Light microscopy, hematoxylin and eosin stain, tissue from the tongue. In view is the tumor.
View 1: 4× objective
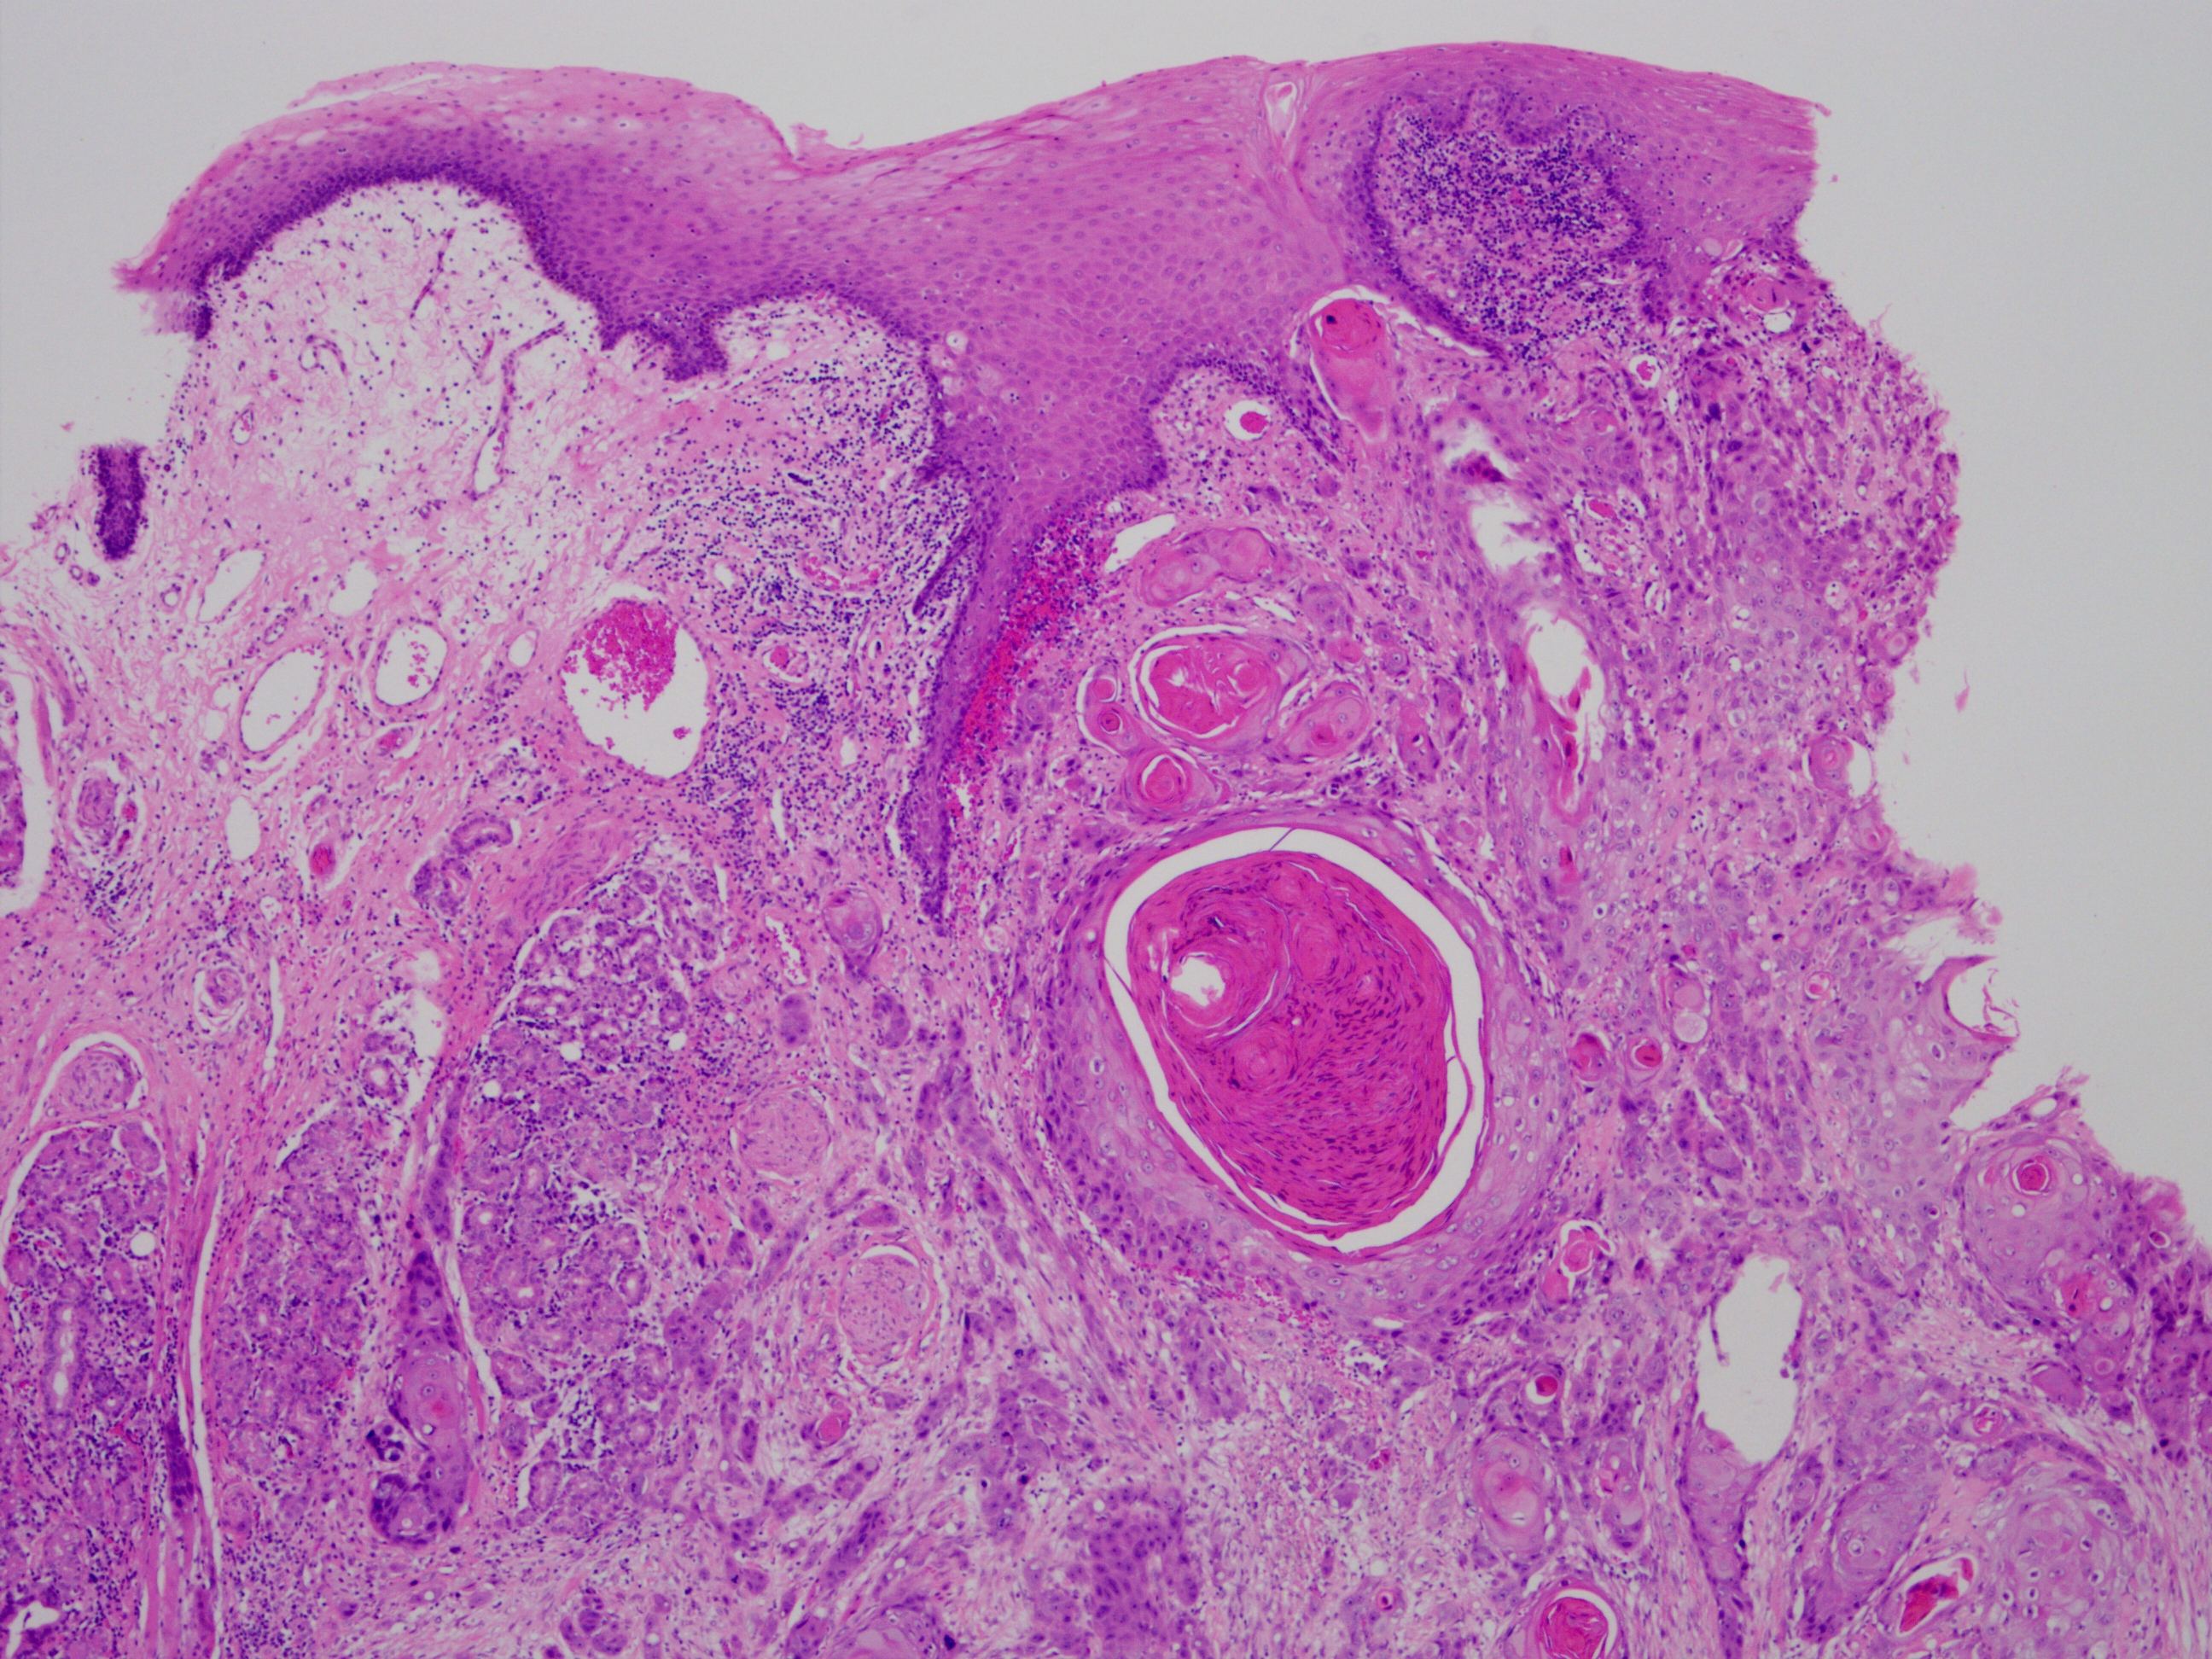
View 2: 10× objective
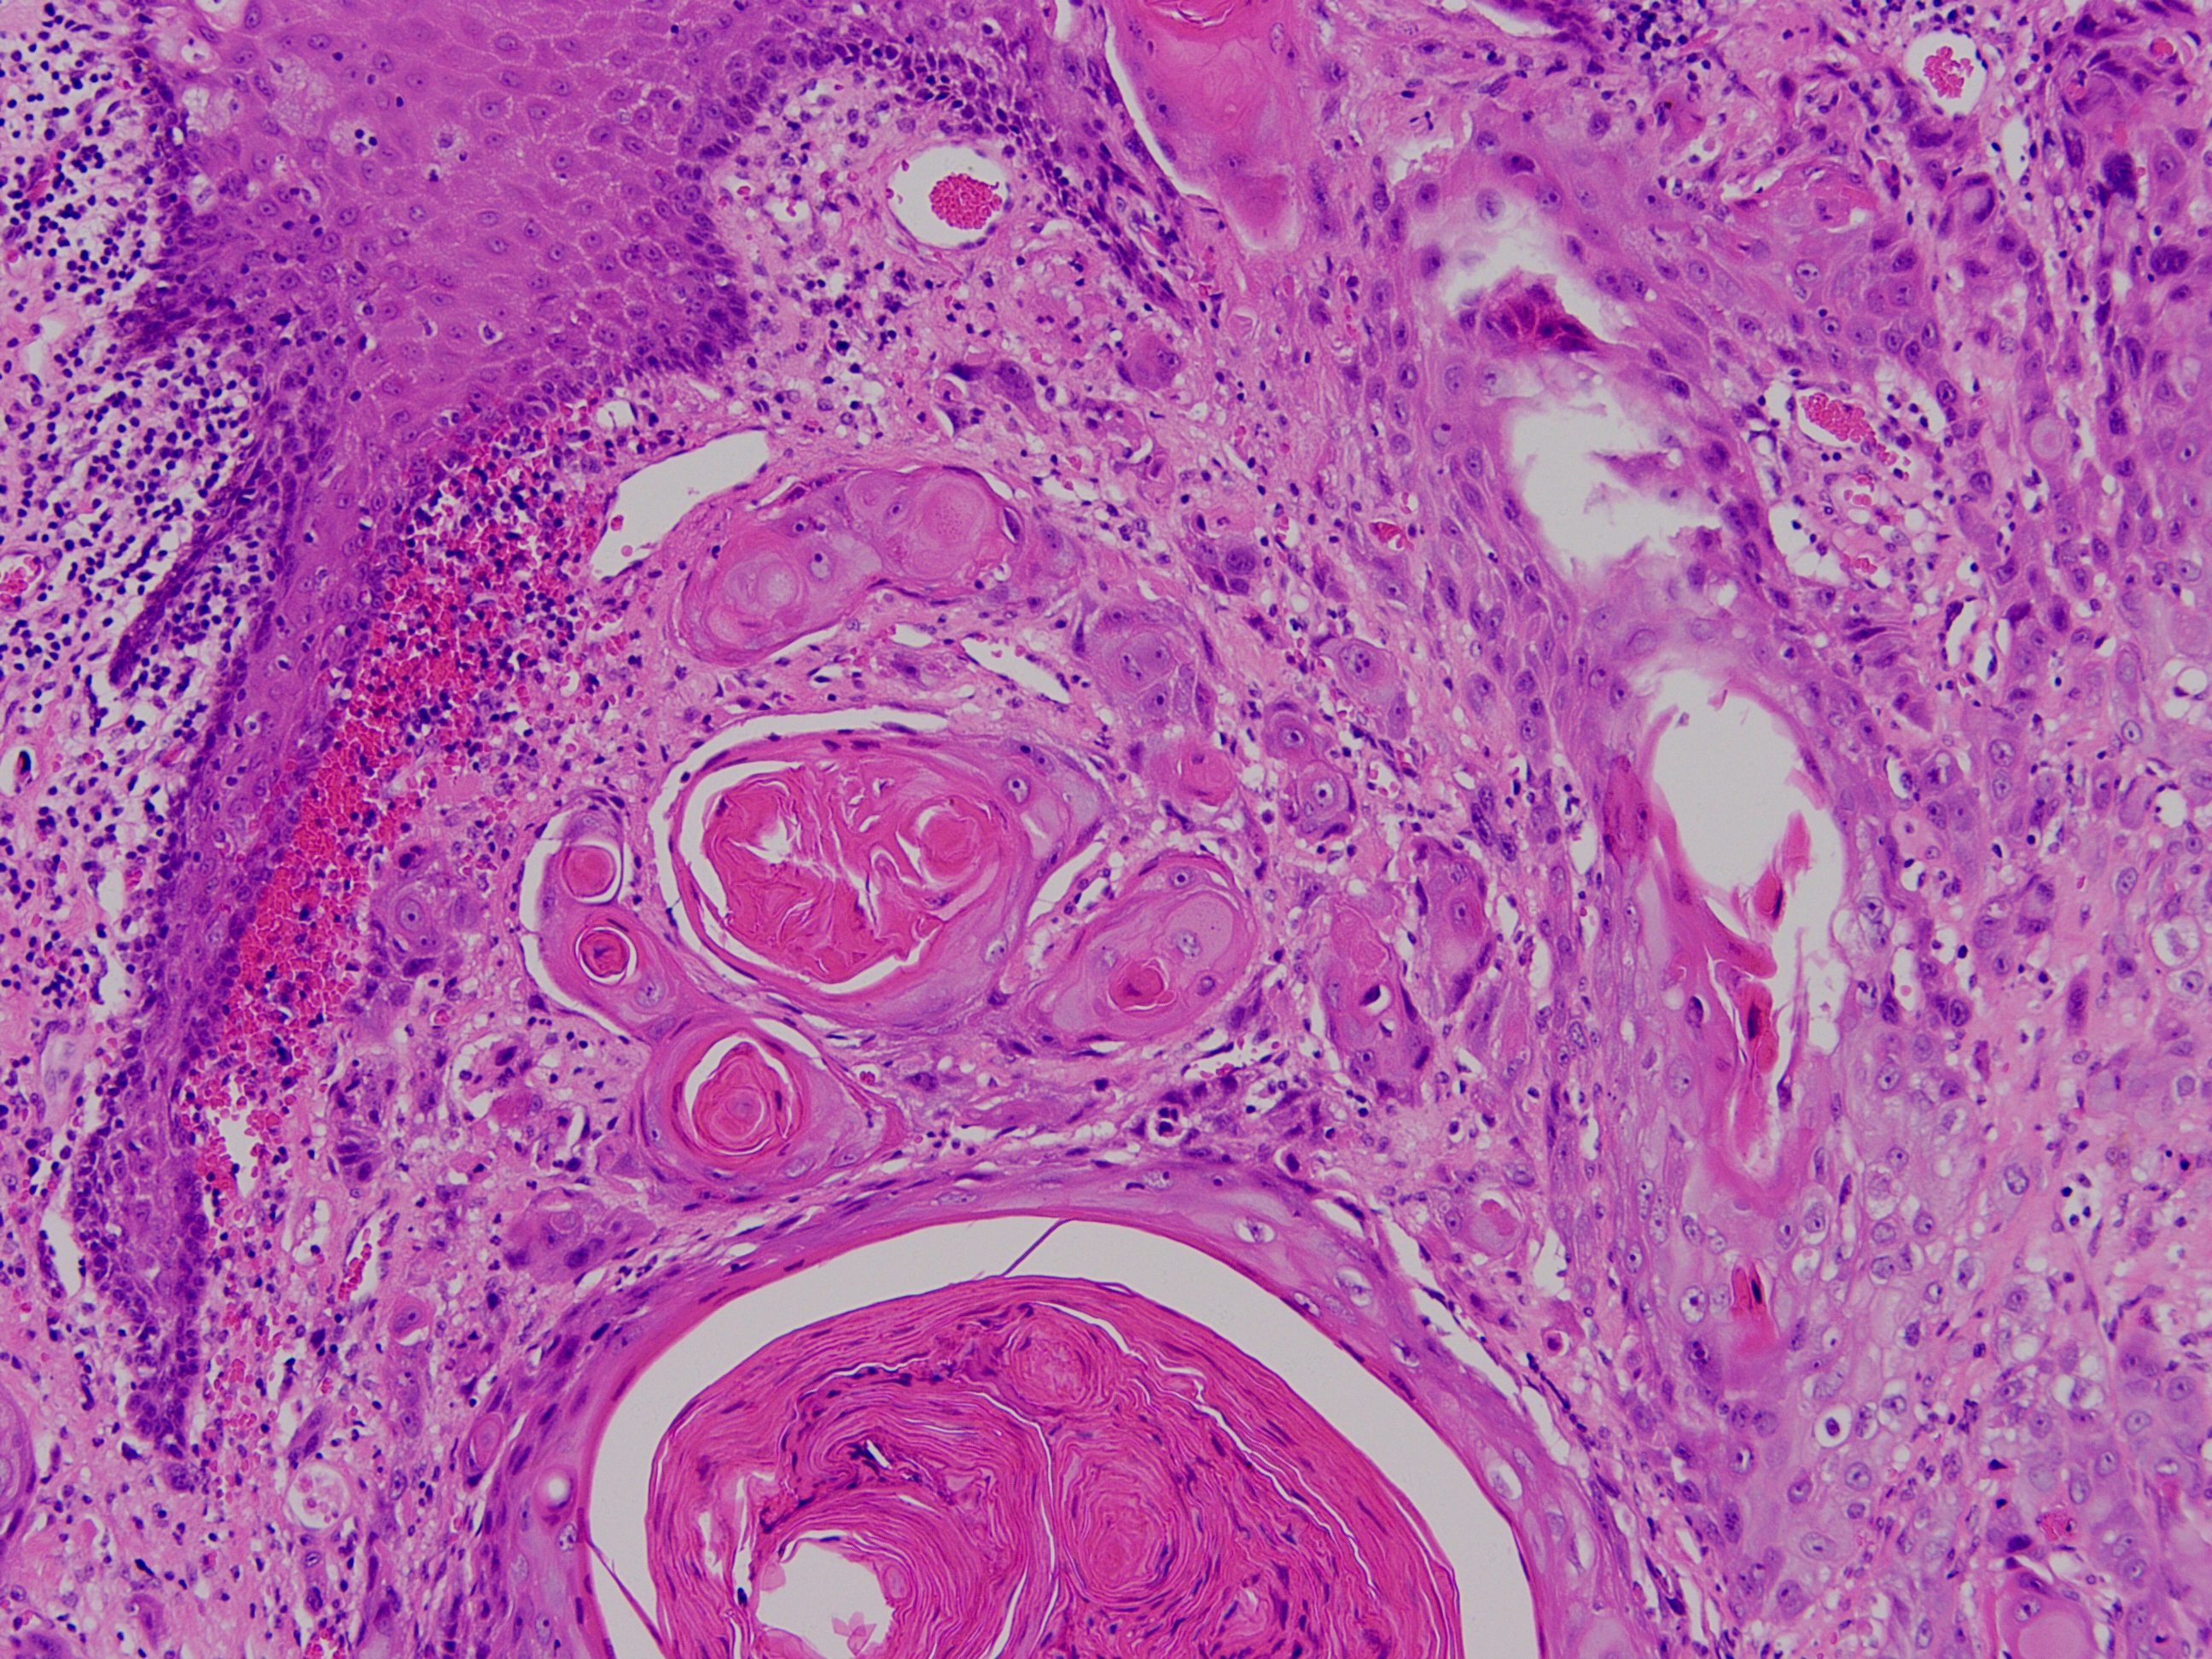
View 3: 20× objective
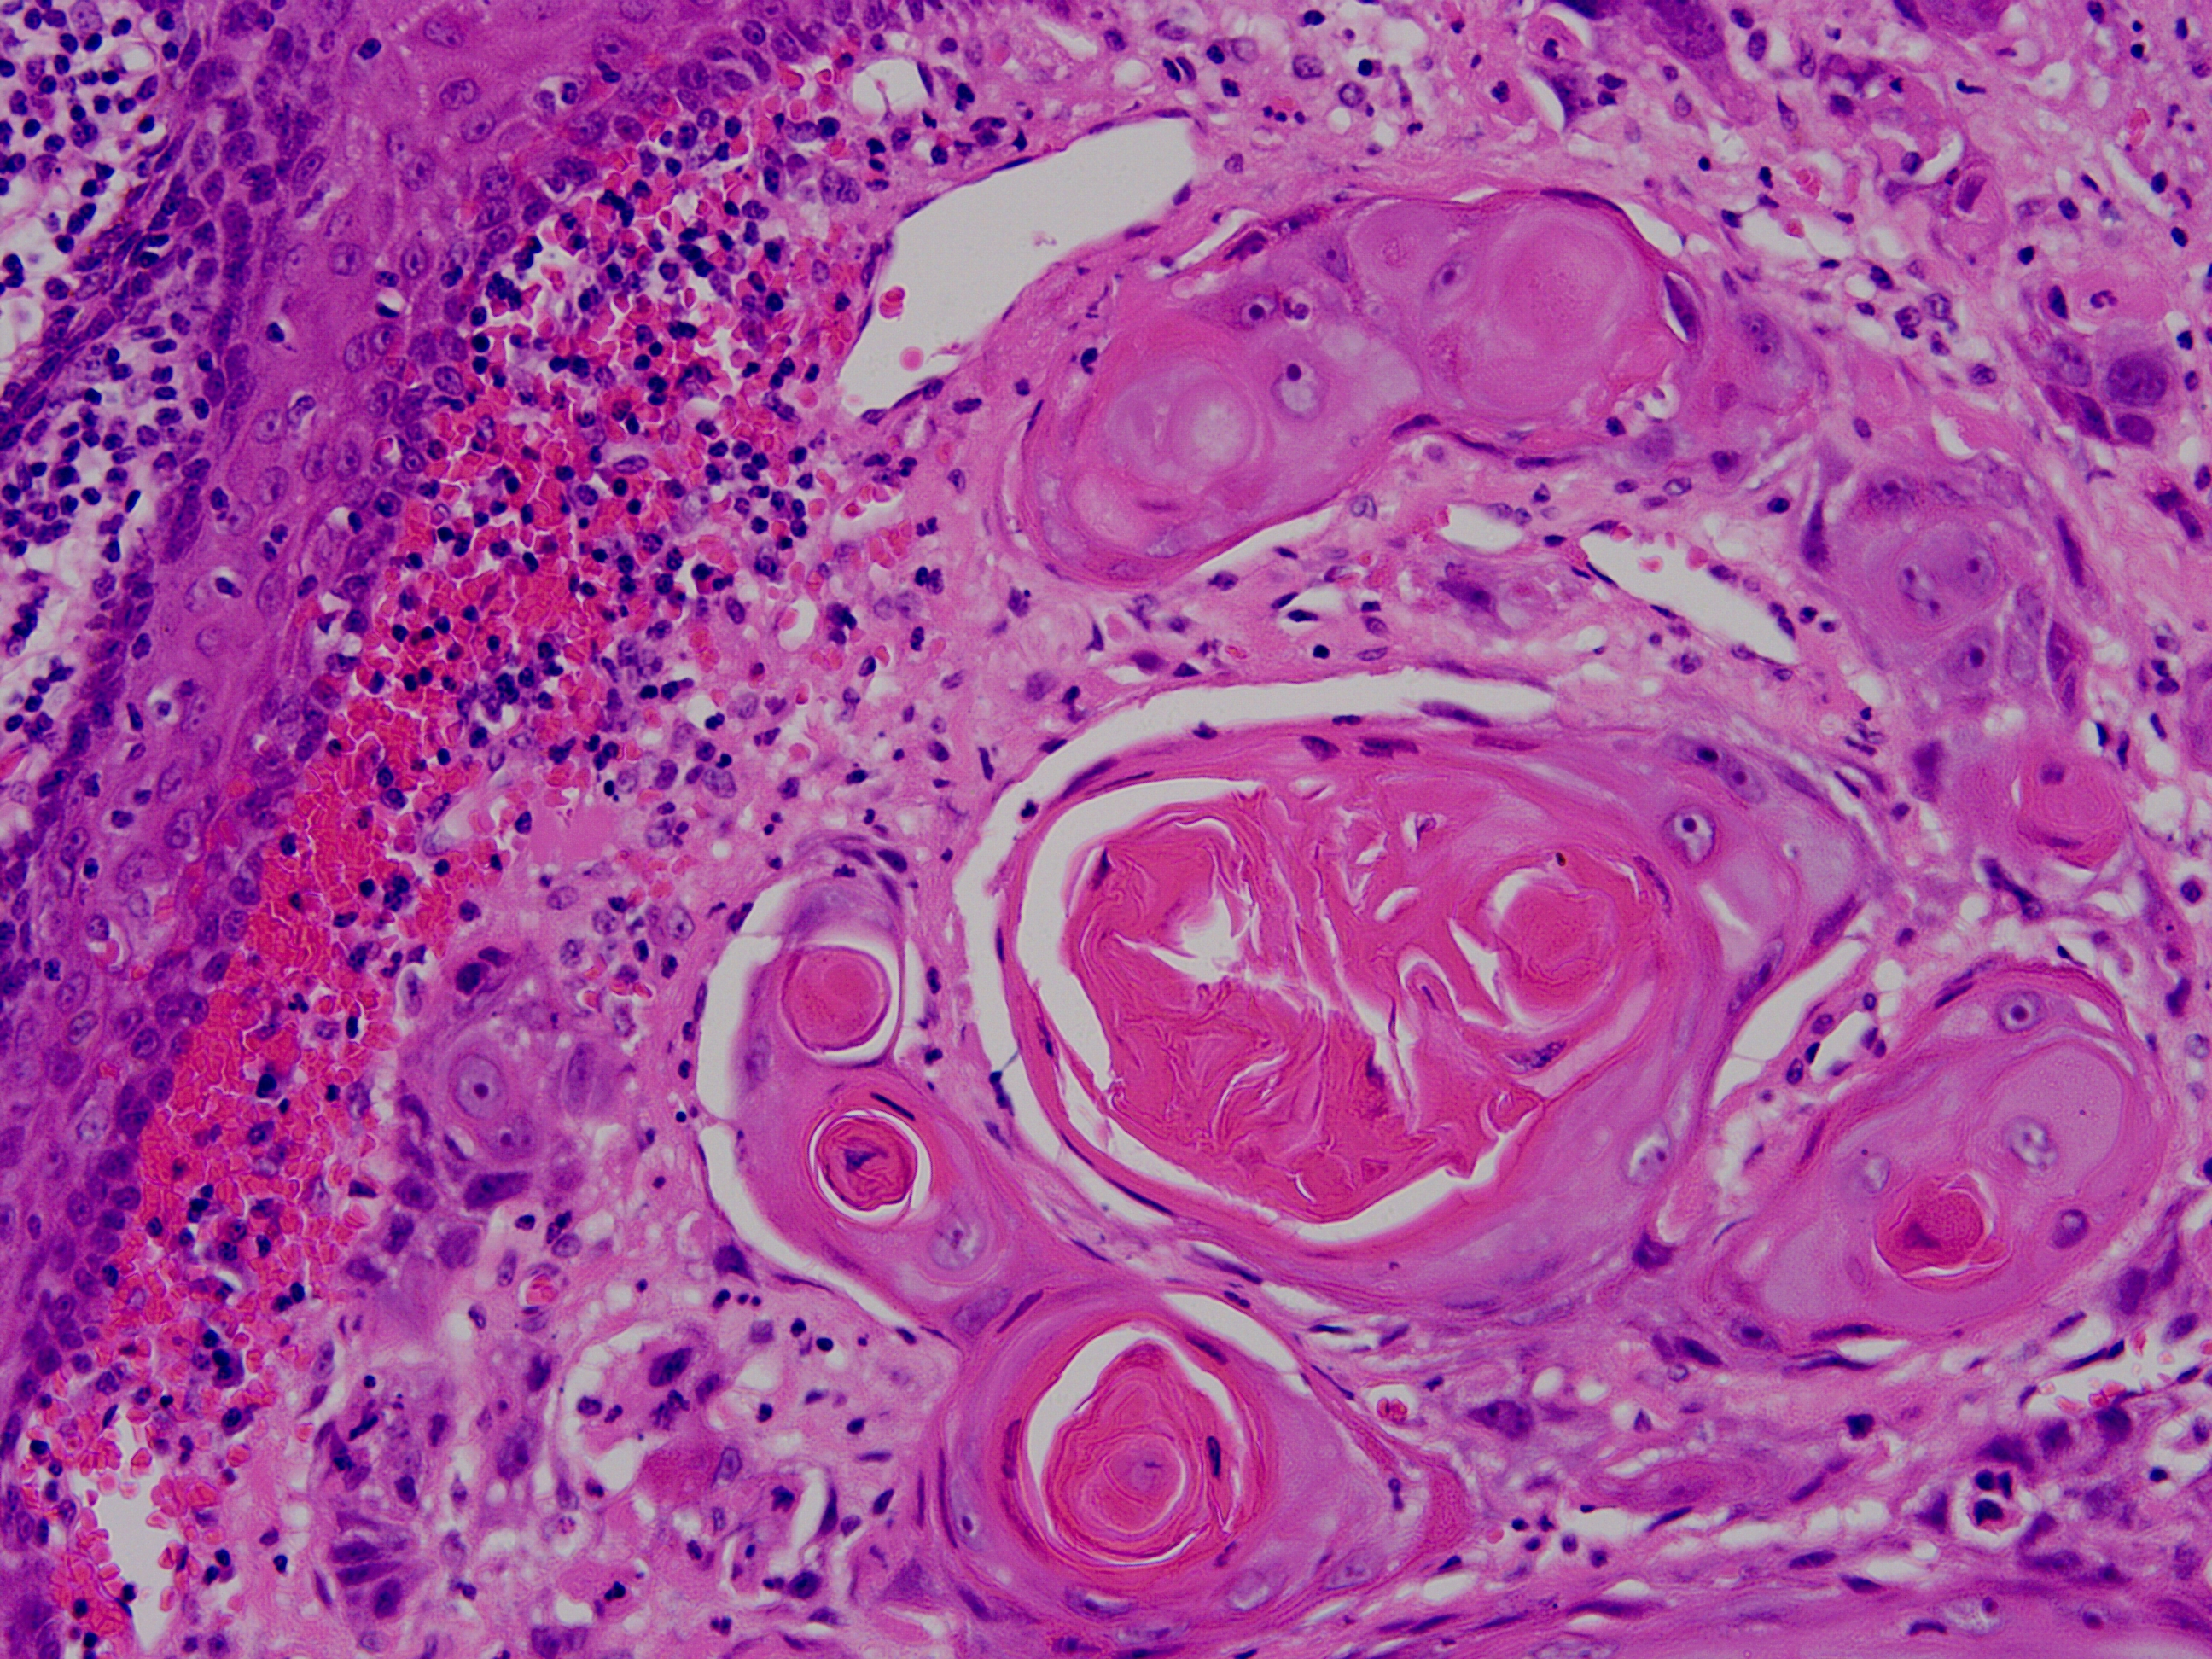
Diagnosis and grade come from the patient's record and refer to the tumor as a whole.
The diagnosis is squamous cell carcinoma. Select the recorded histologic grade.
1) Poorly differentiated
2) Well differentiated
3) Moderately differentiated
Moderately differentiated (option 3).